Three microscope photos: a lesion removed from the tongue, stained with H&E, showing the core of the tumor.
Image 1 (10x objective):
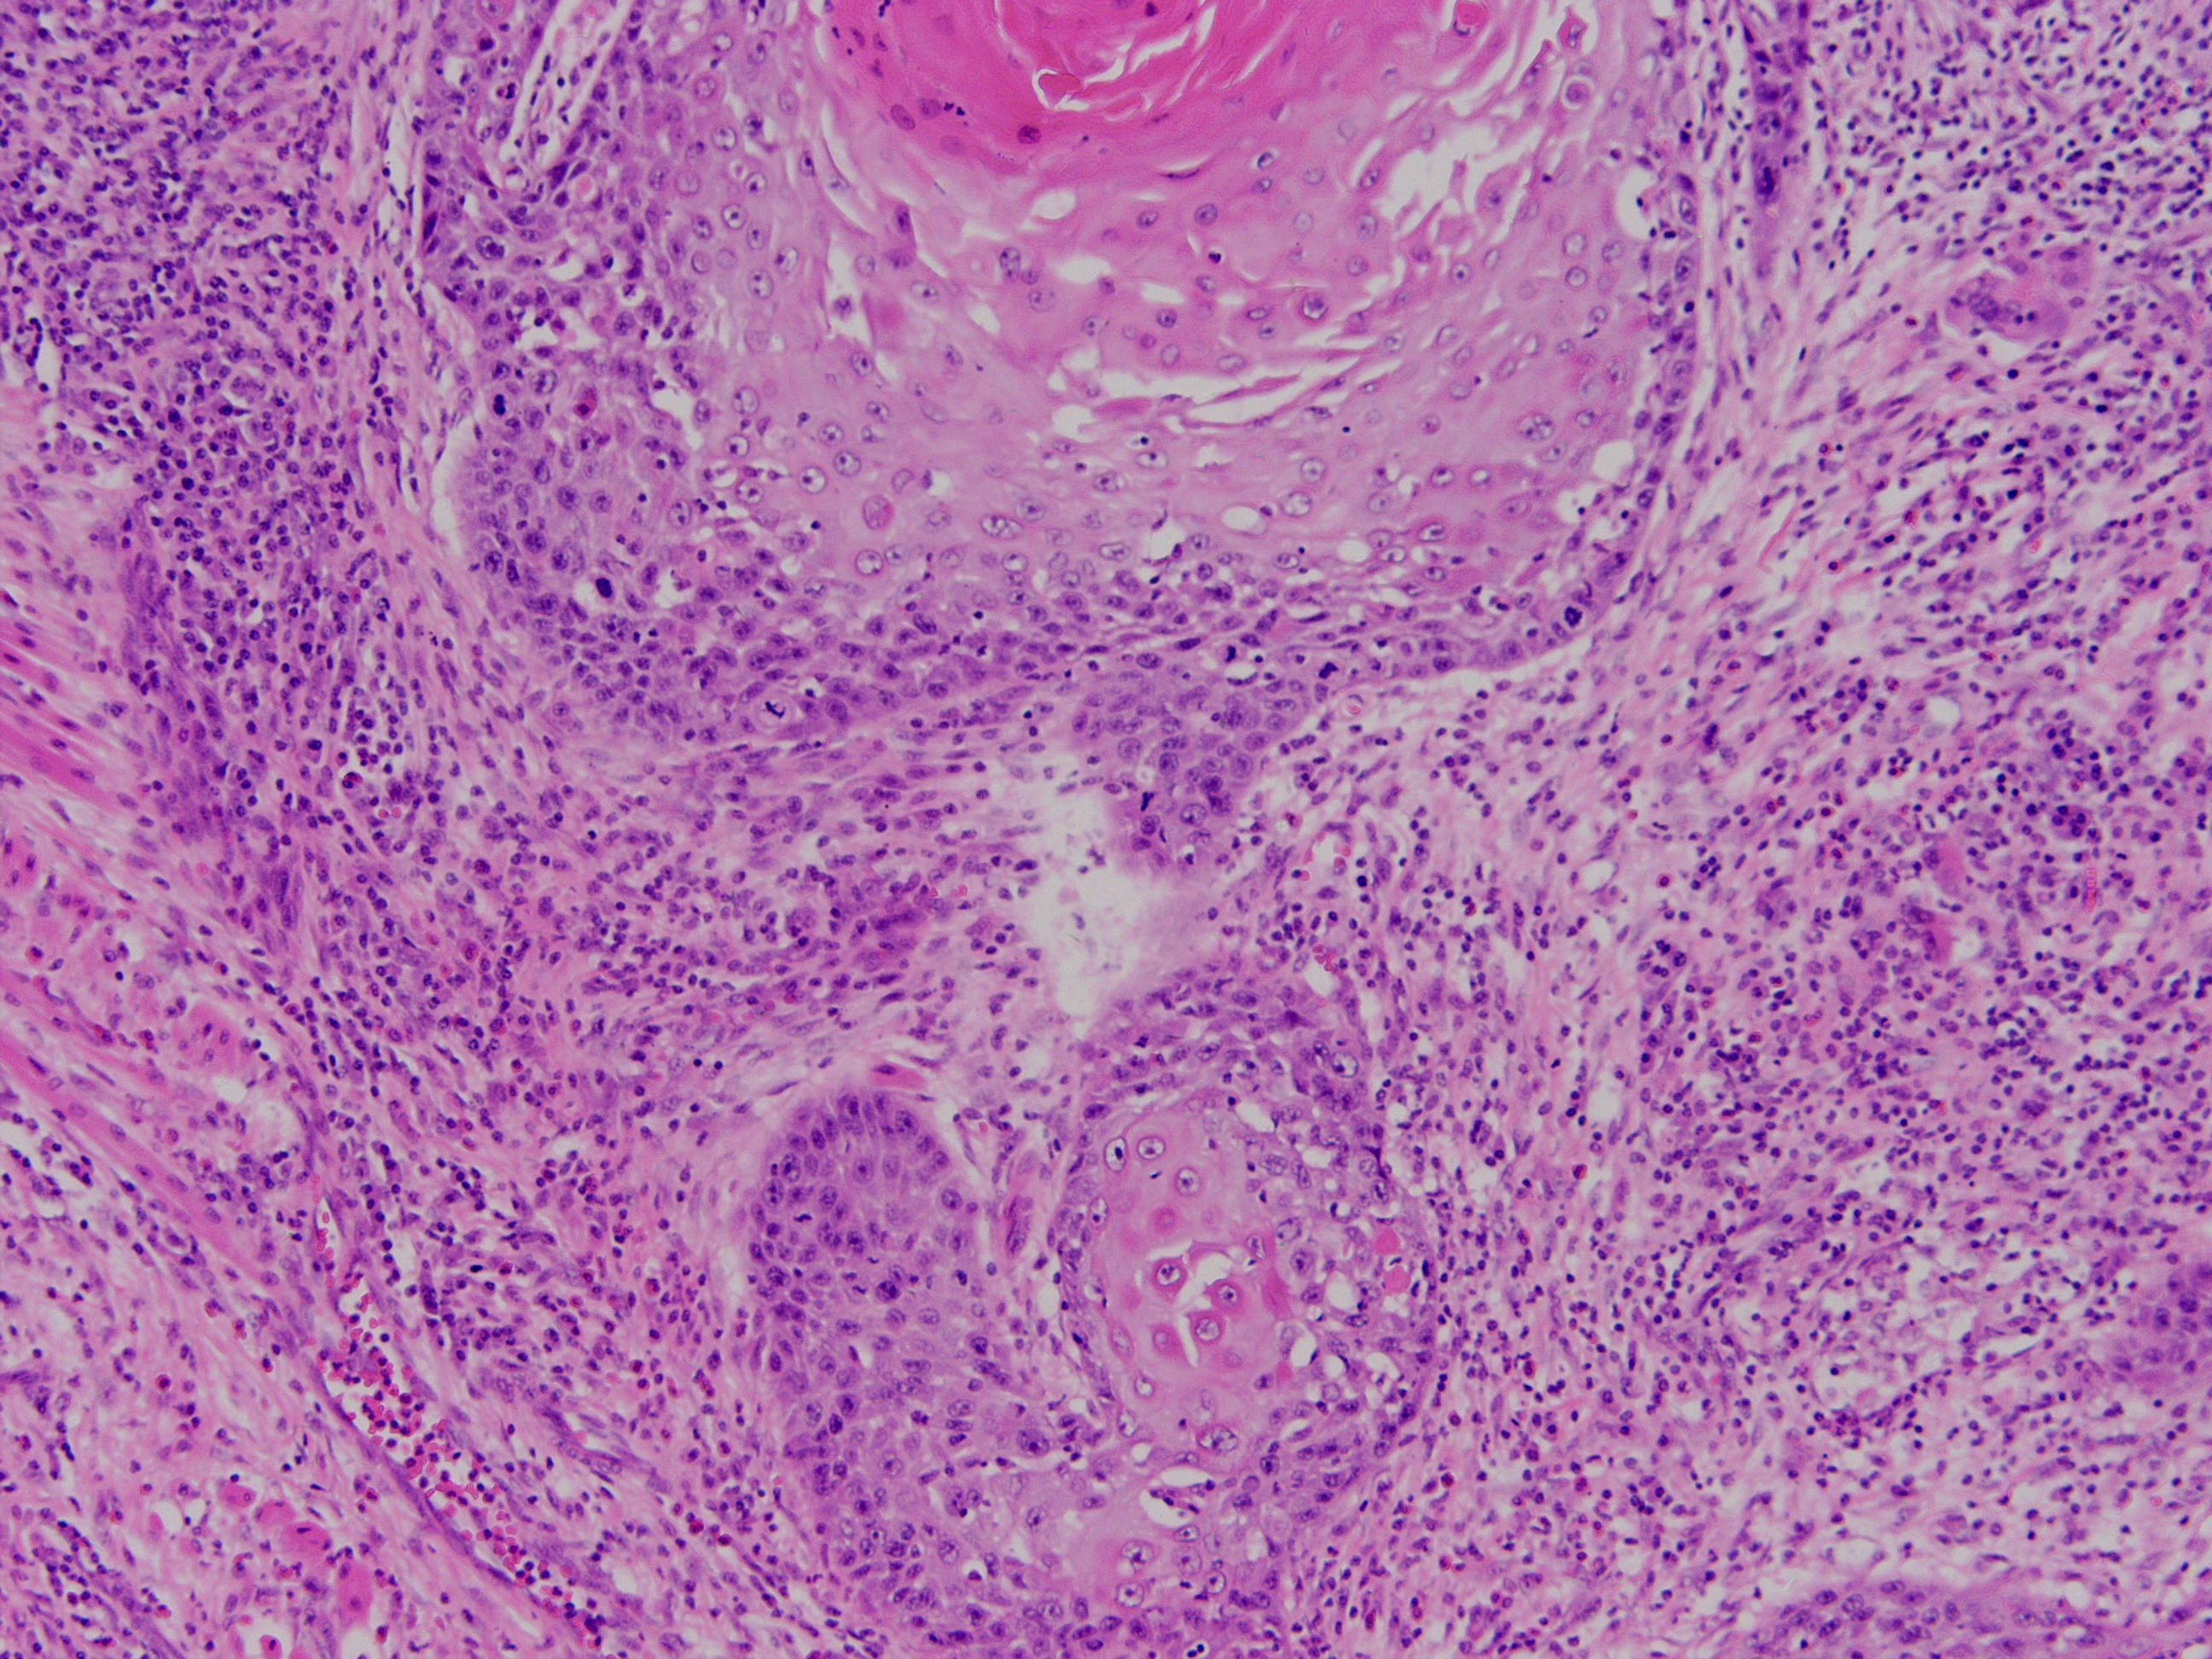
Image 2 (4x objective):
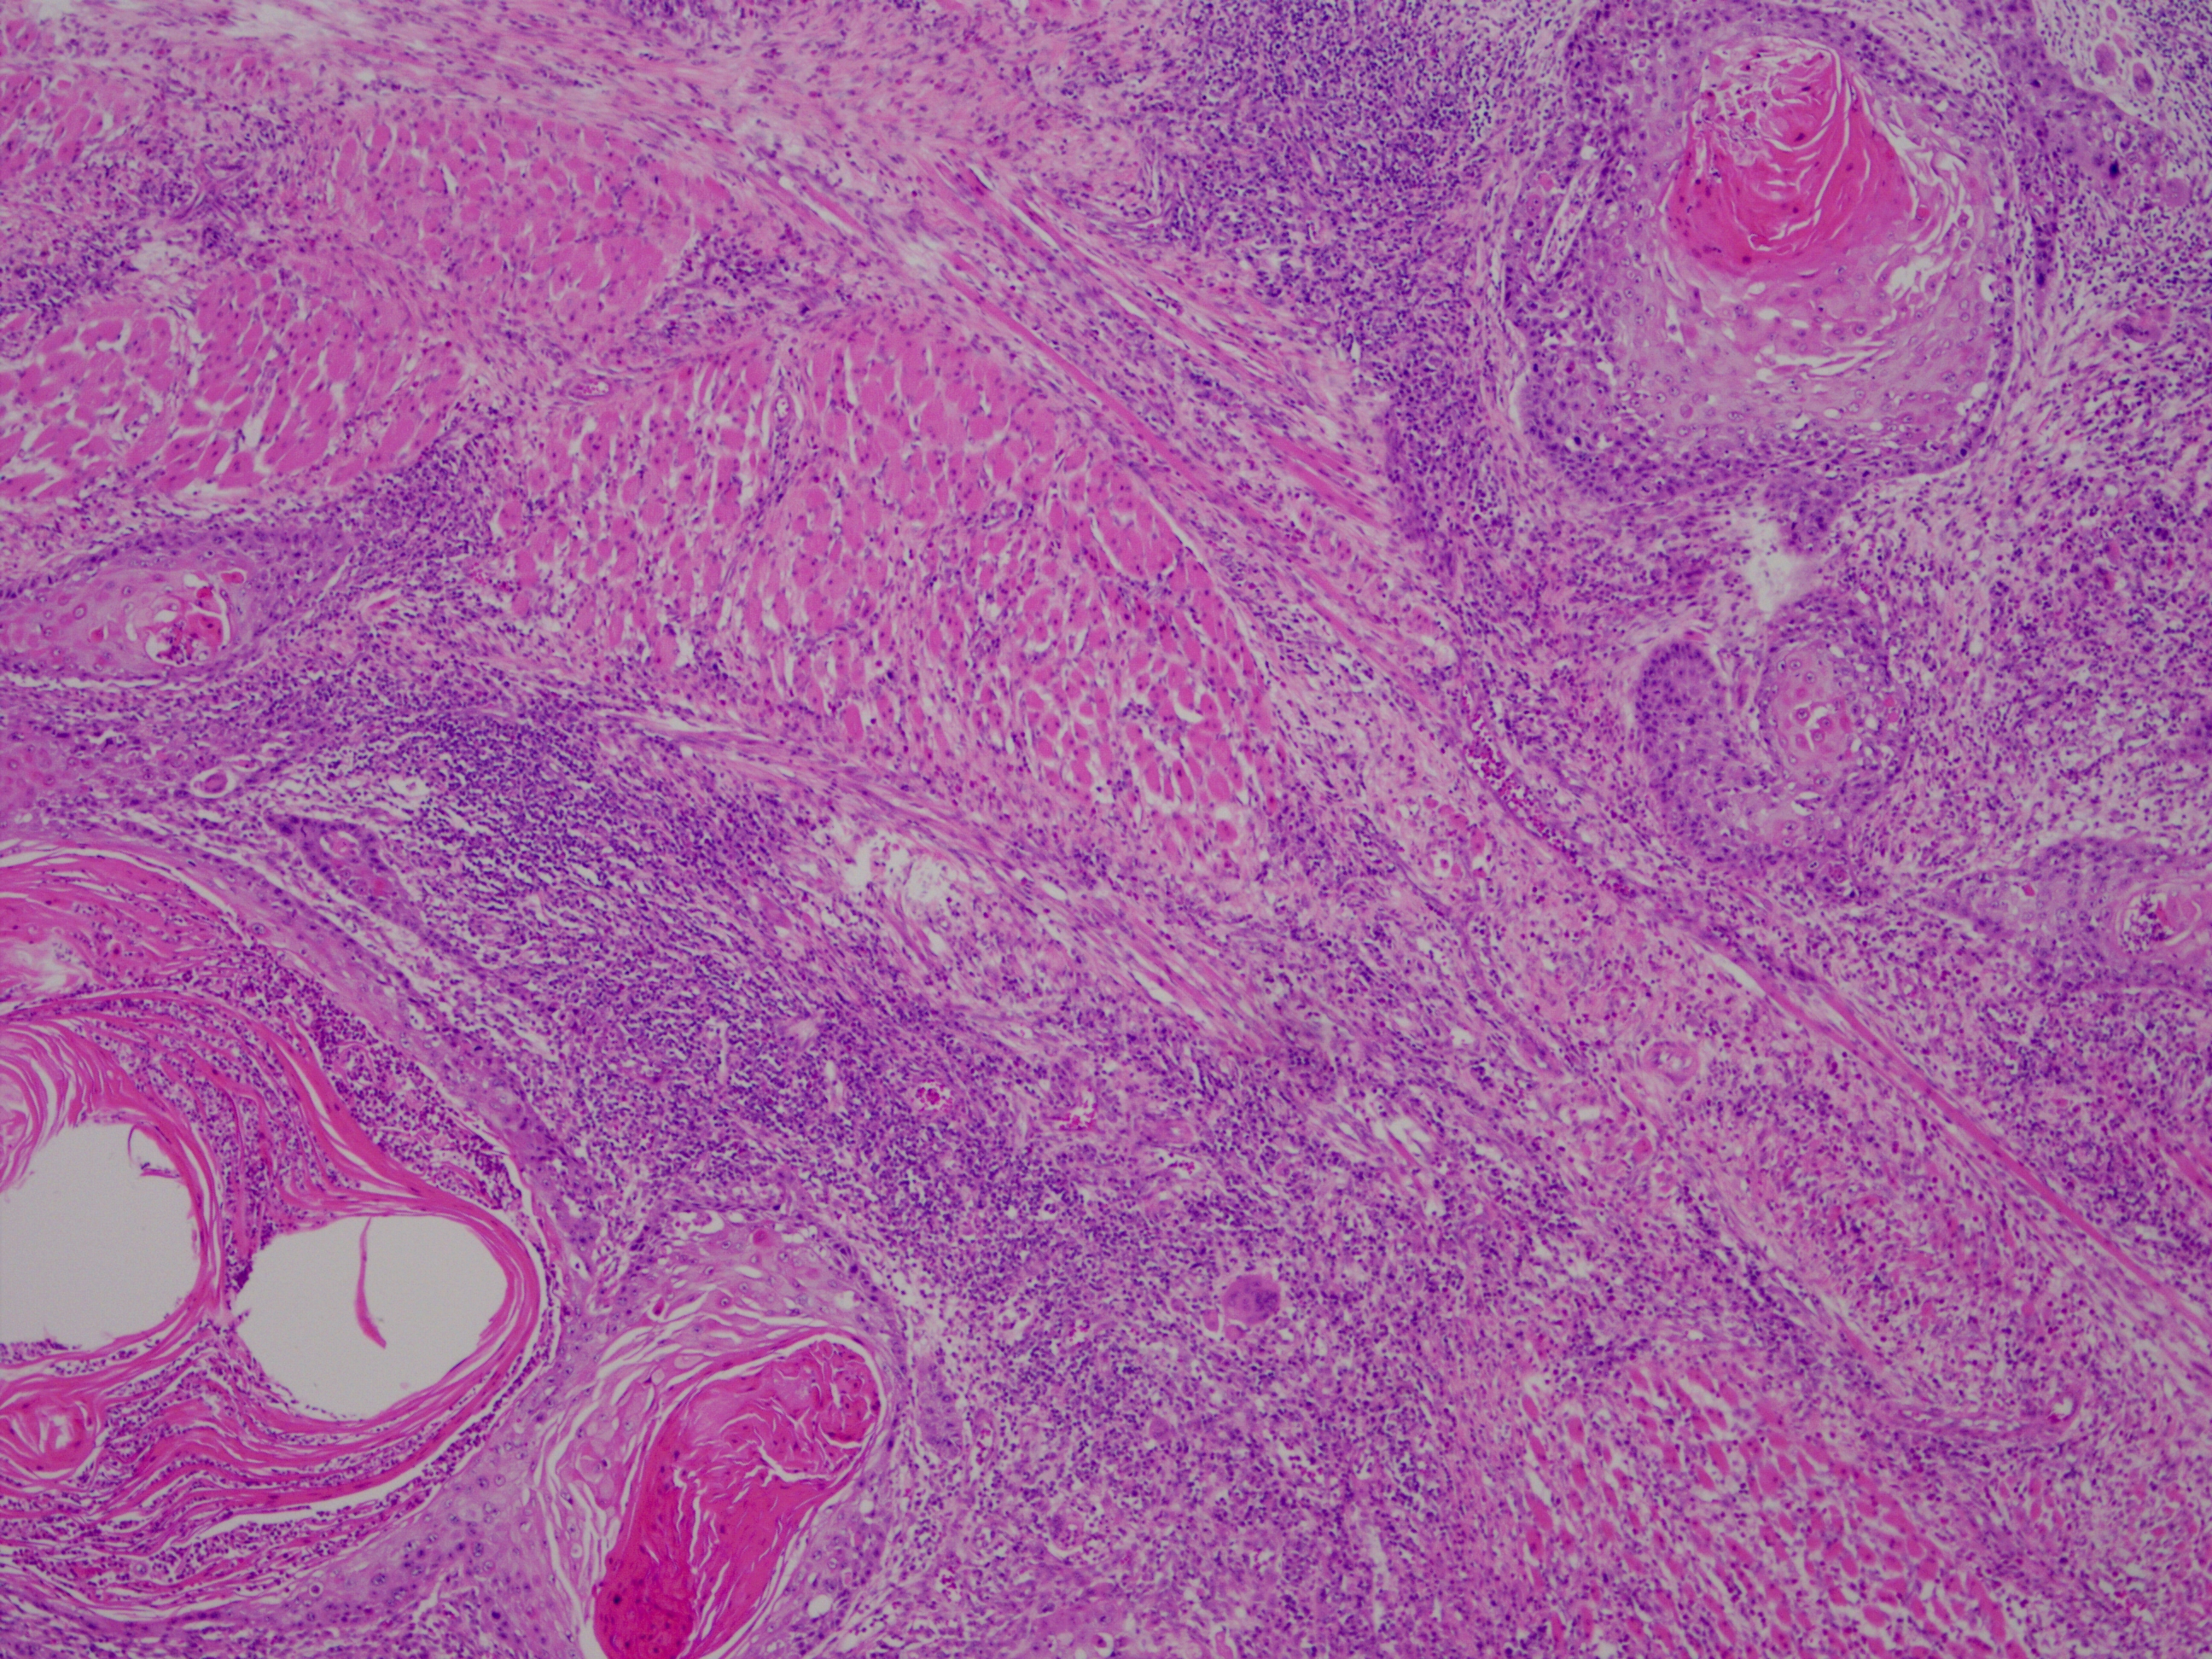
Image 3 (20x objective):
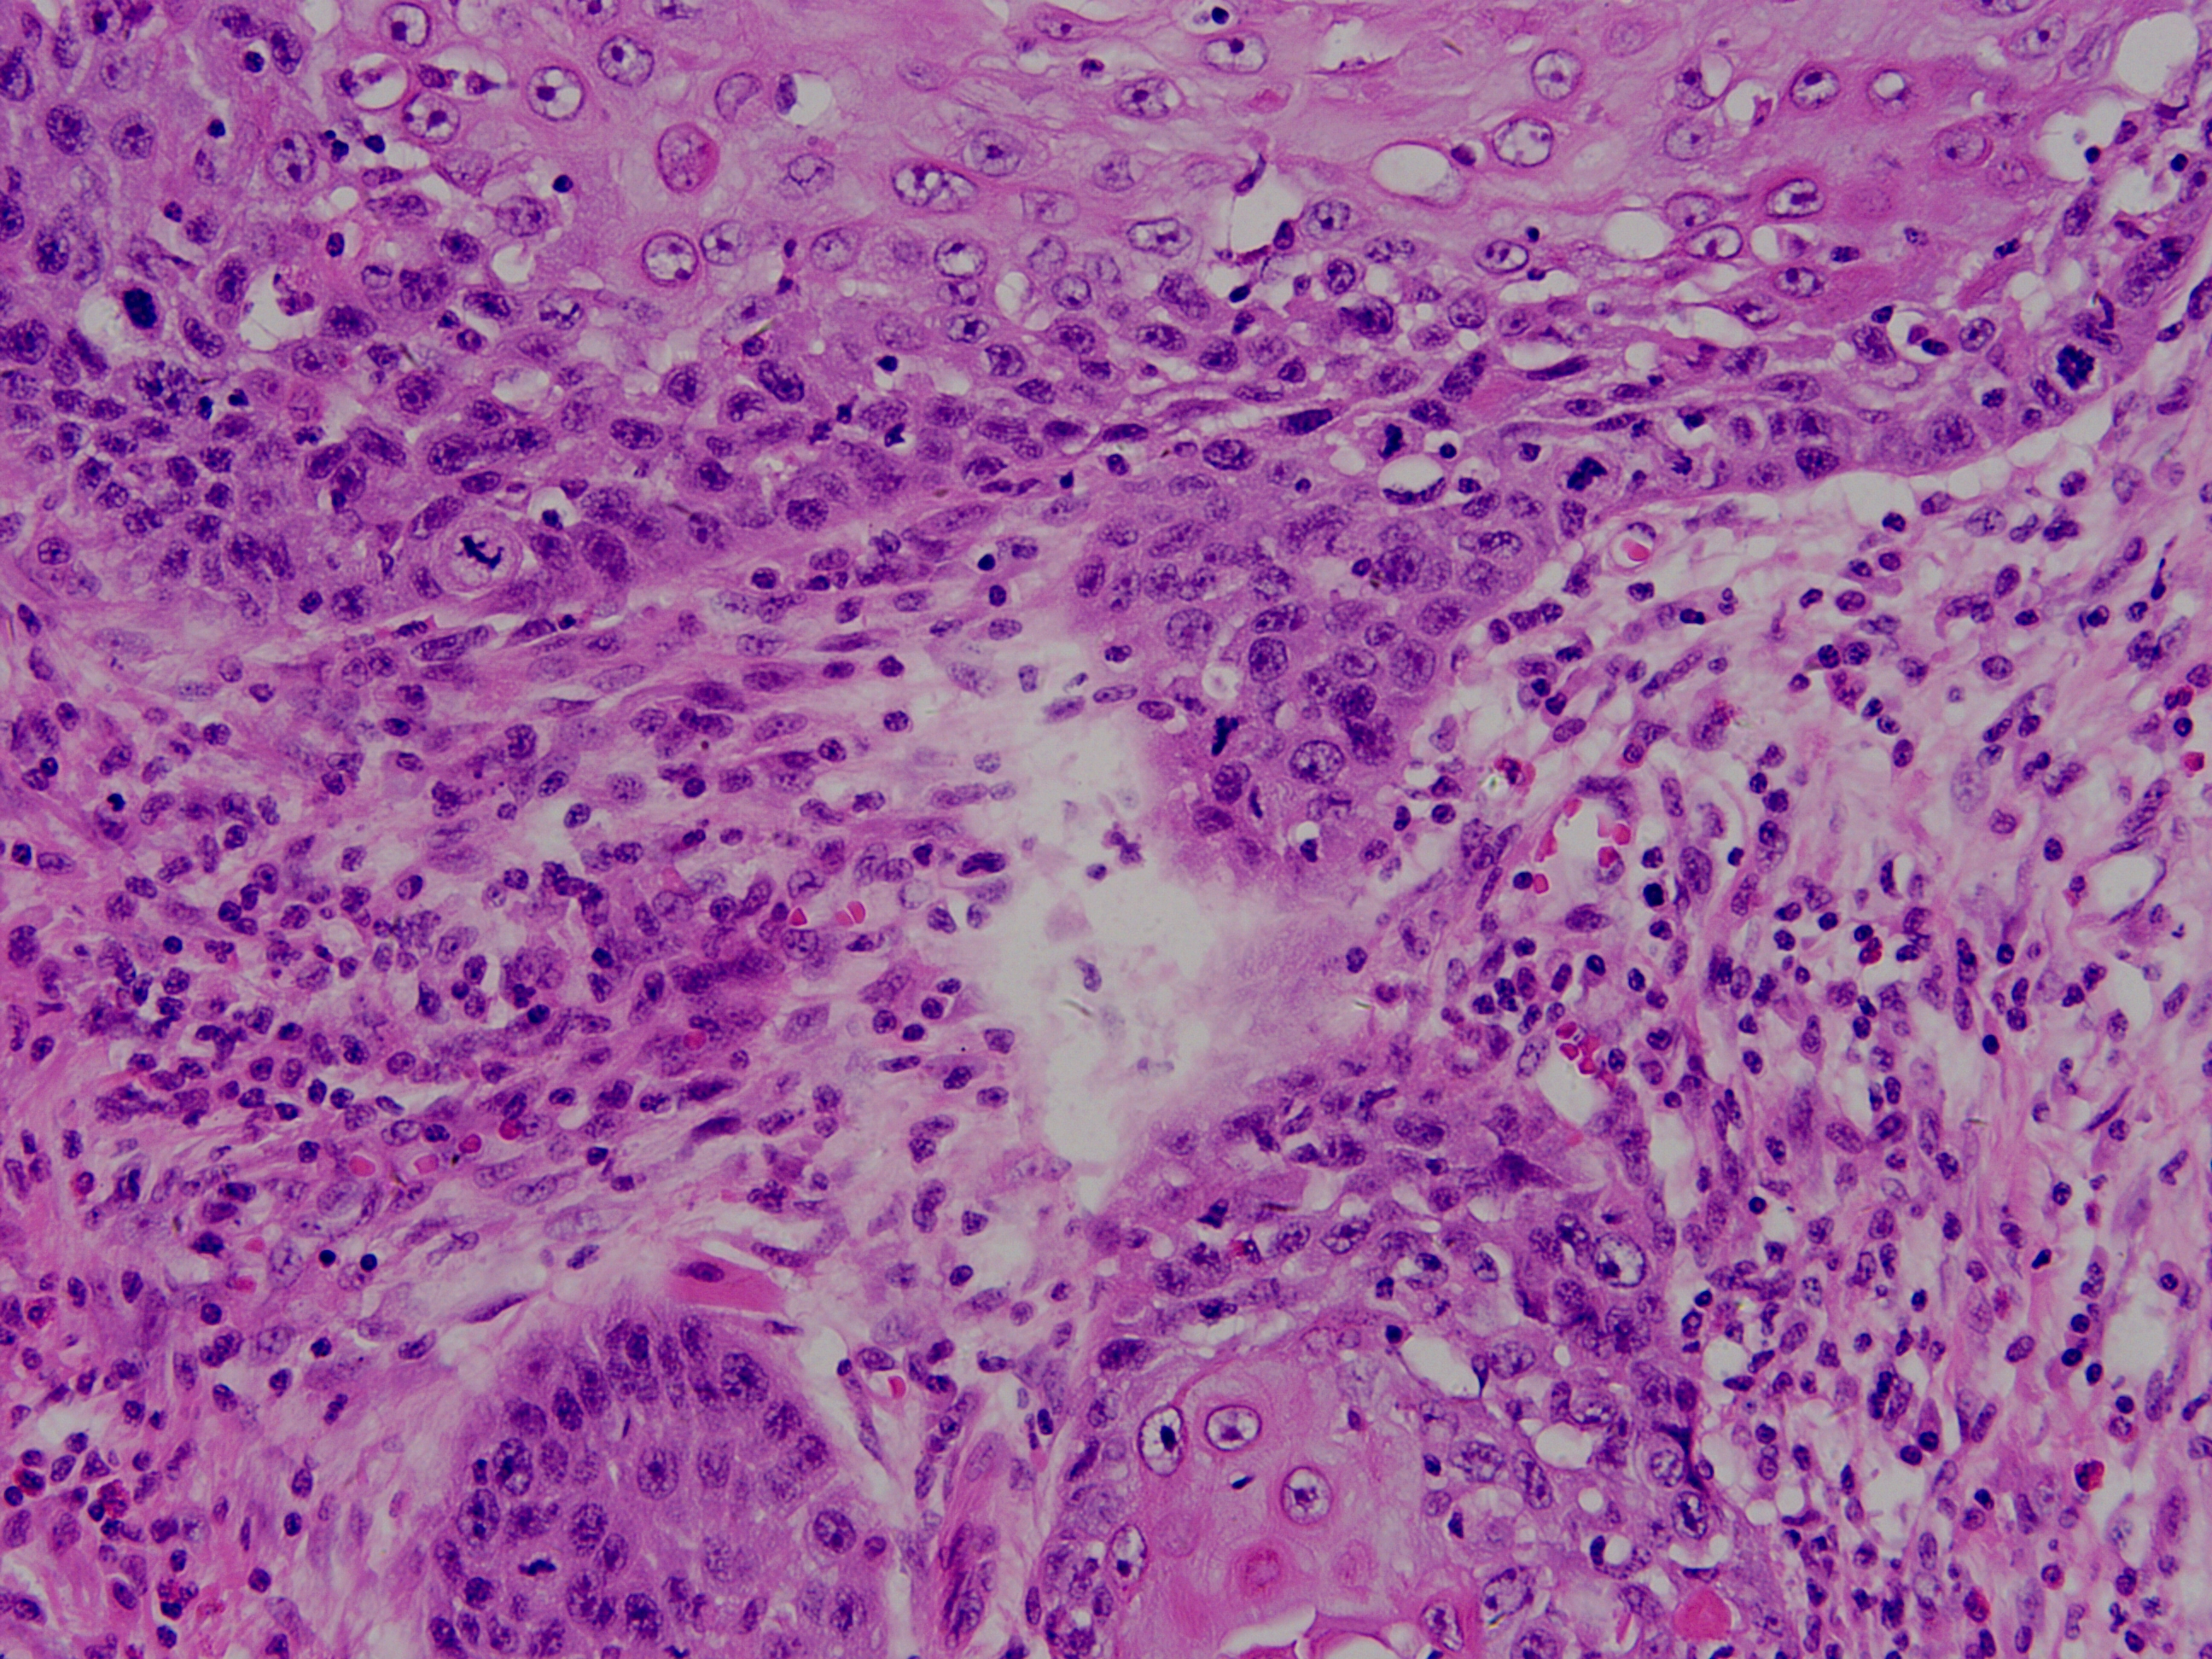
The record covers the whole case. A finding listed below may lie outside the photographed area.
{"diagnosis": "oral squamous cell carcinoma", "differentiation": "well differentiated", "recorded_in_chart": {"vascular_invasion": false, "perineural_invasion": false, "lymph_node_metastasis": false, "resection_margin": "clear of tumor"}}